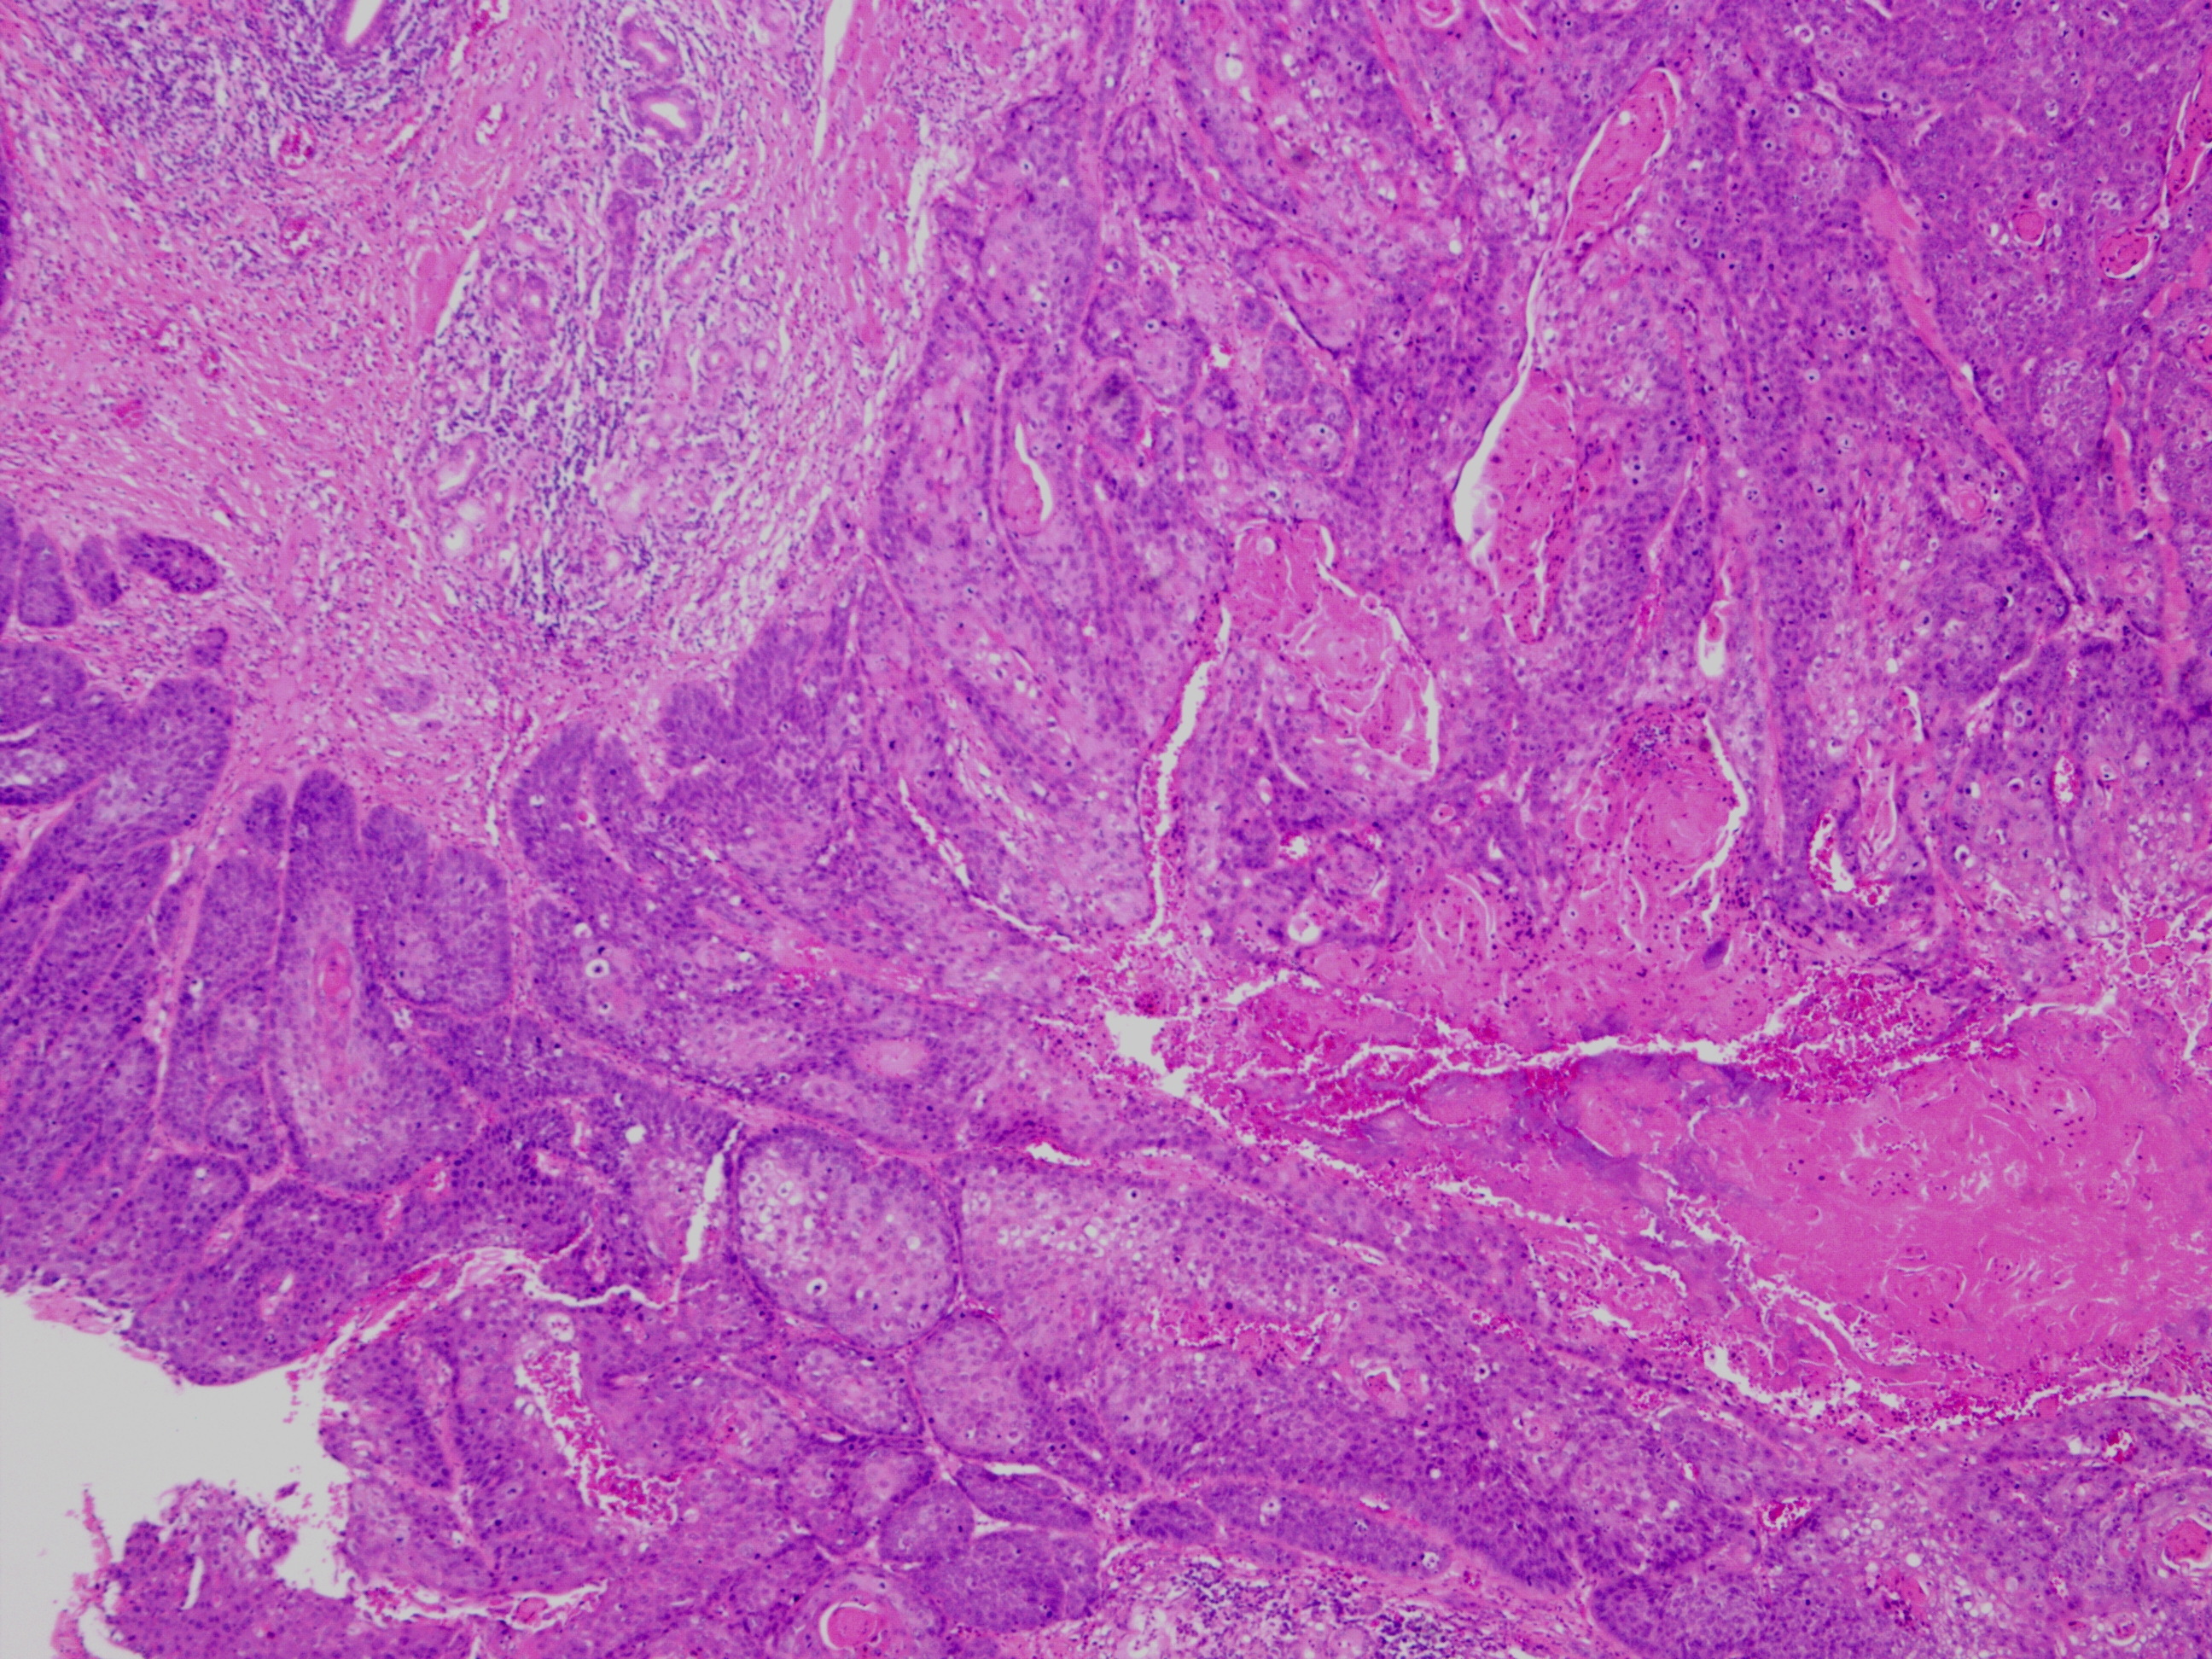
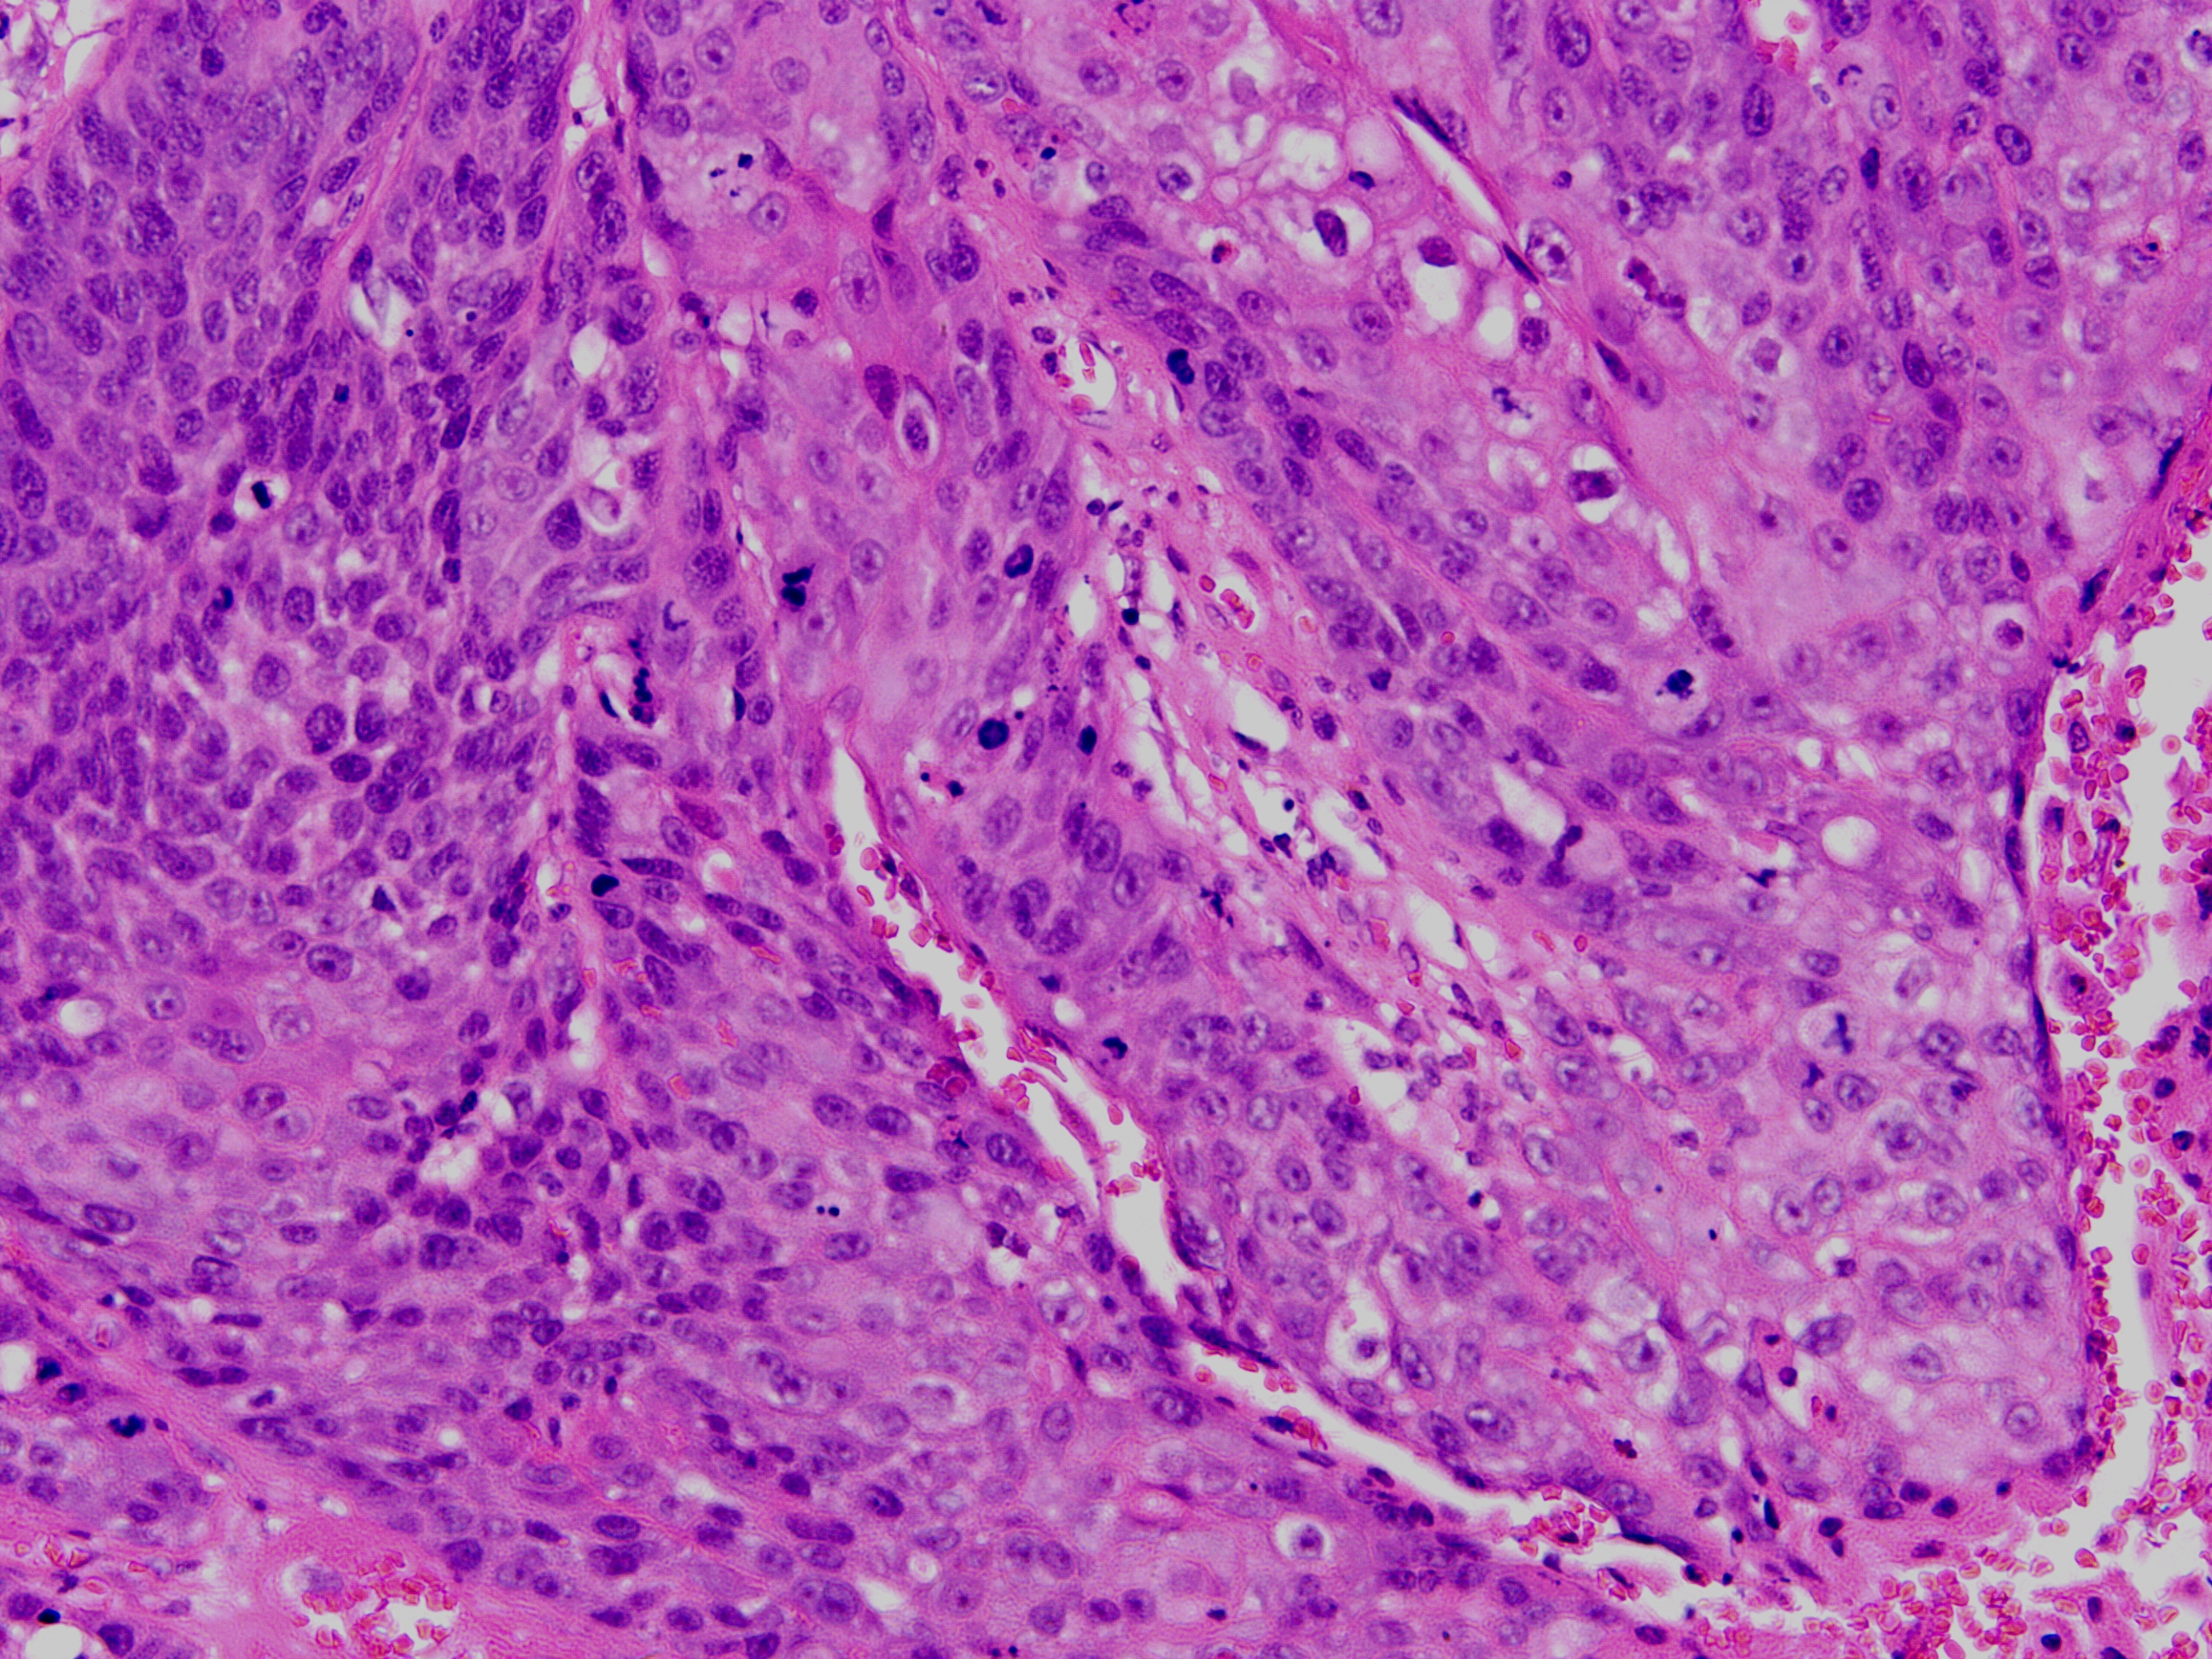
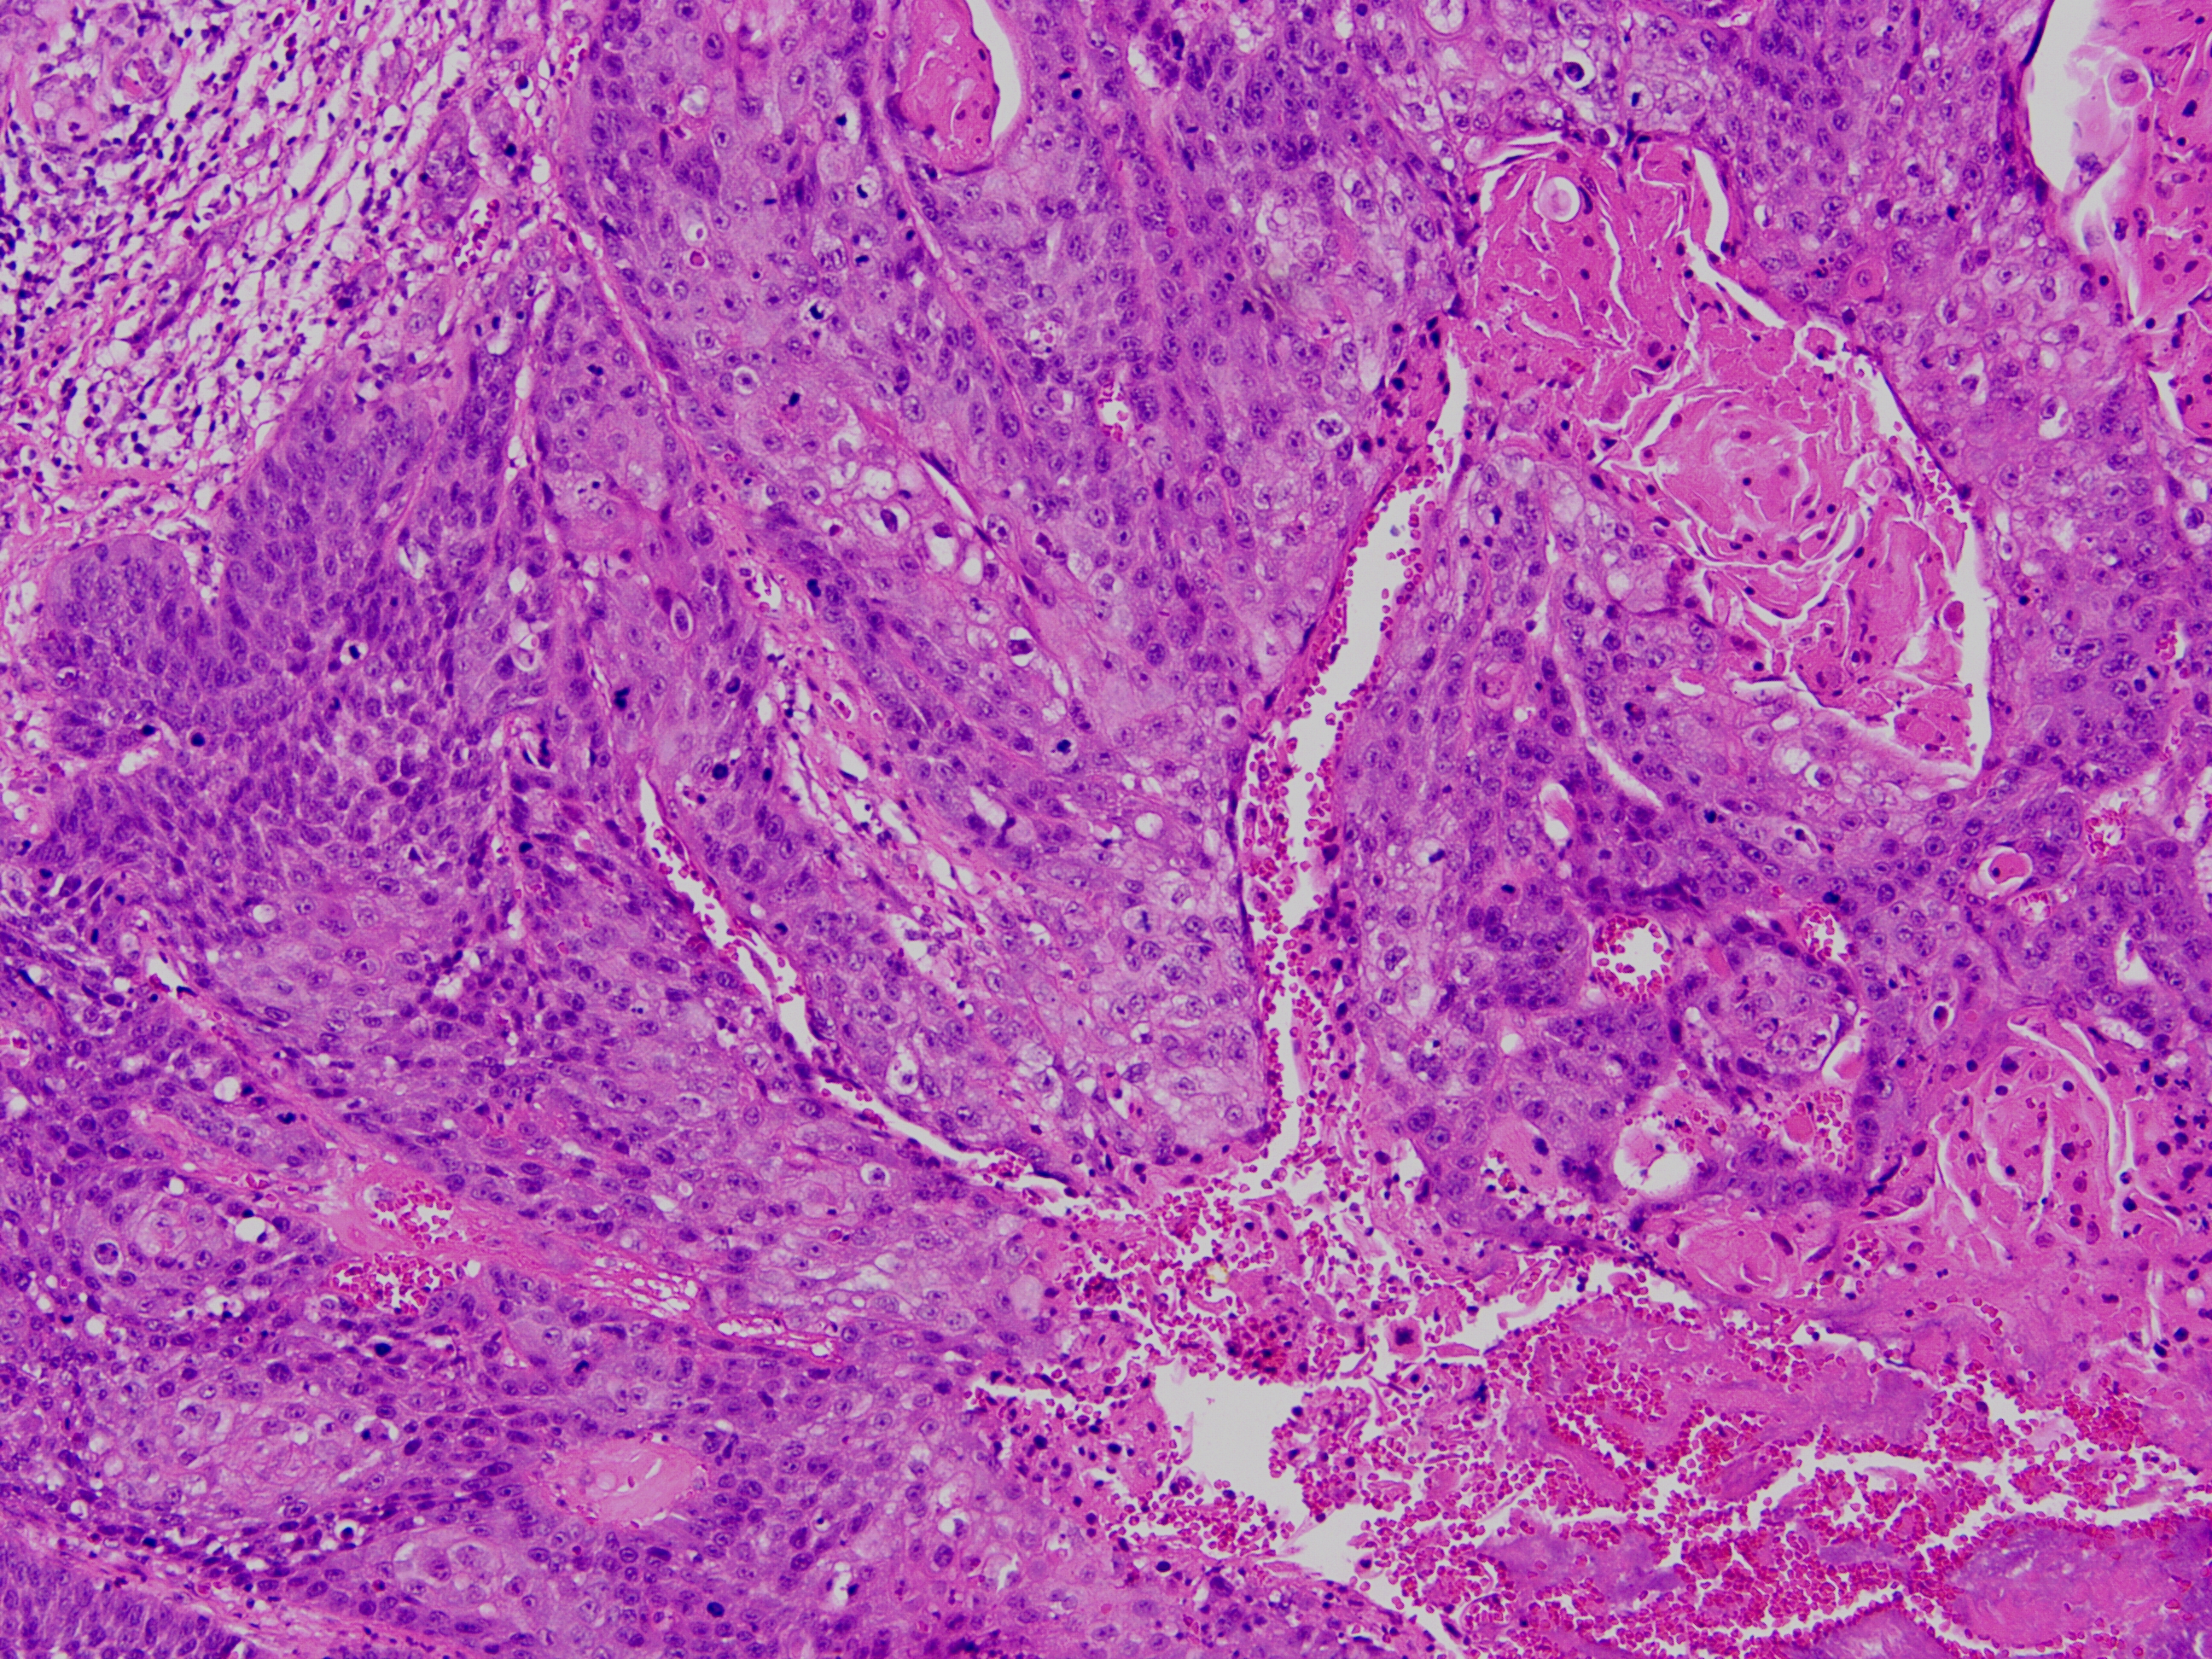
H&E-stained tissue from a patient who had surgery for a lesion of the oropharynx or palate. The photos show the core of the tumor with objectives of 4×, 20× and 10×, in that order.
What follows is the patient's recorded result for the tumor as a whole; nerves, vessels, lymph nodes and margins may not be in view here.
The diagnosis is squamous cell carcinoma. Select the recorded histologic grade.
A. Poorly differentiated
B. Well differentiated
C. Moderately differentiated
Moderately differentiated (option C).
The record also documents perineural invasion. No evidence of intravascular tumor emboli or lymph node metastasis is recorded. The record gives the resection margin as negative.